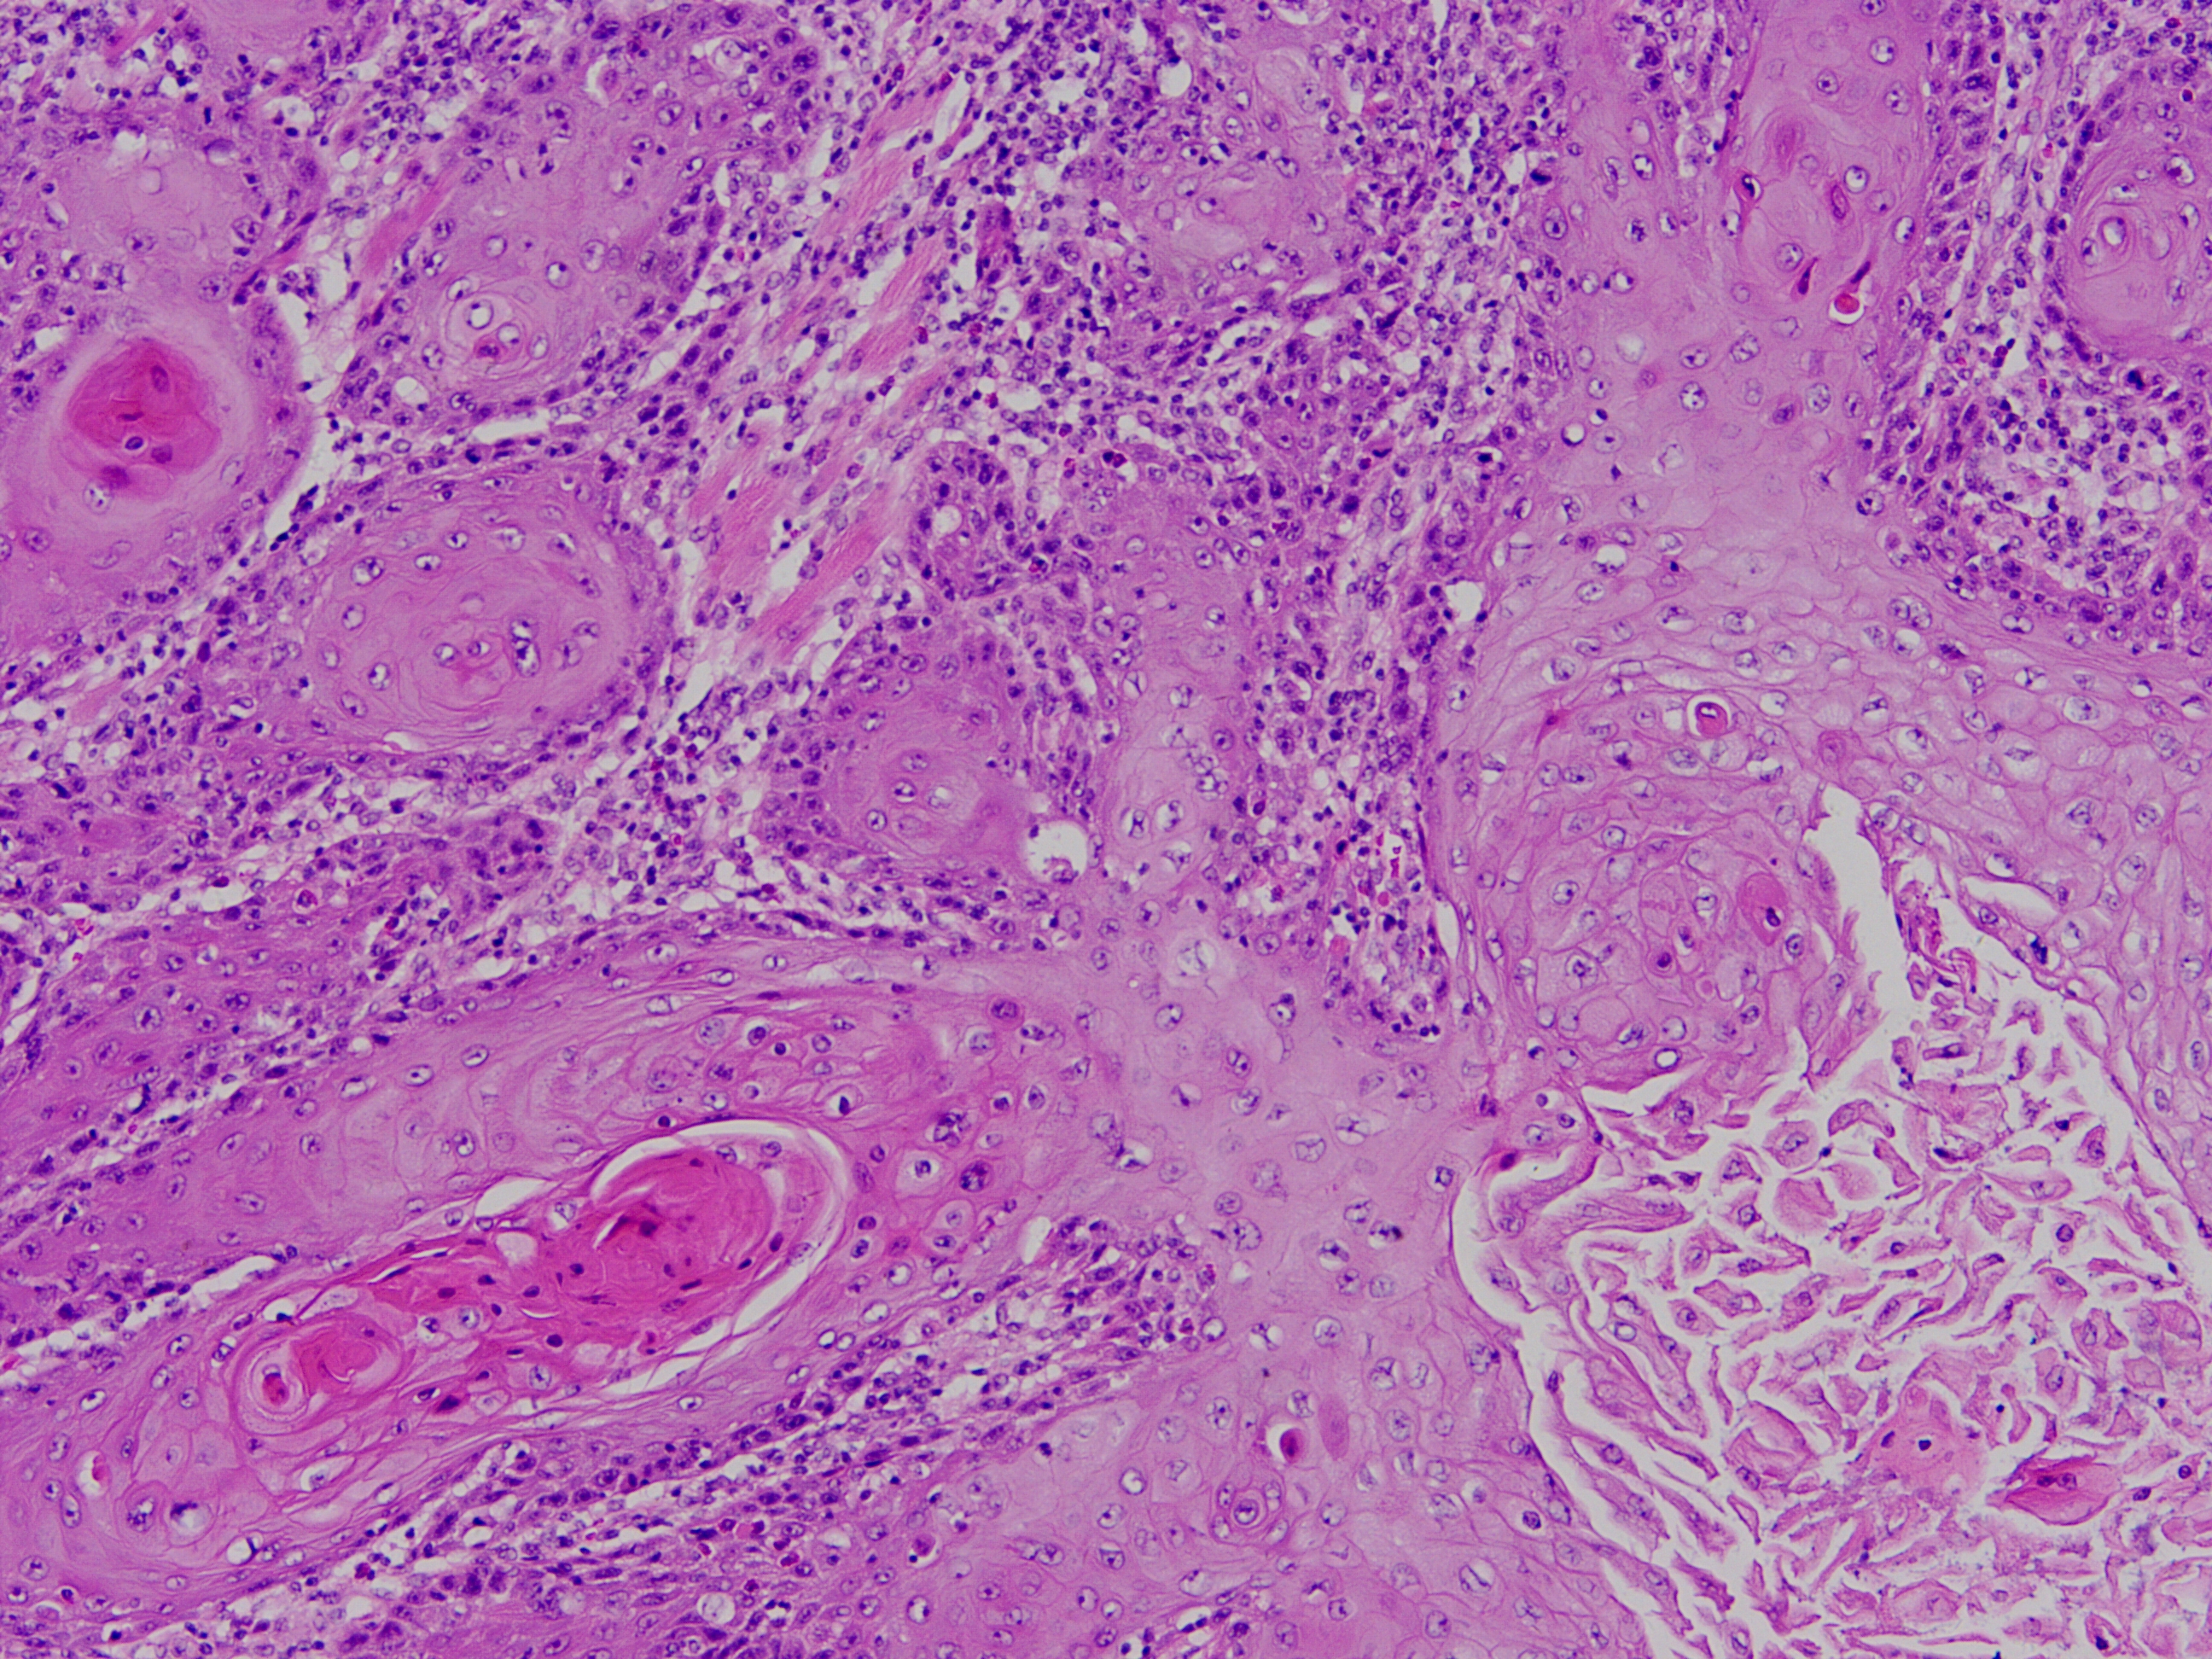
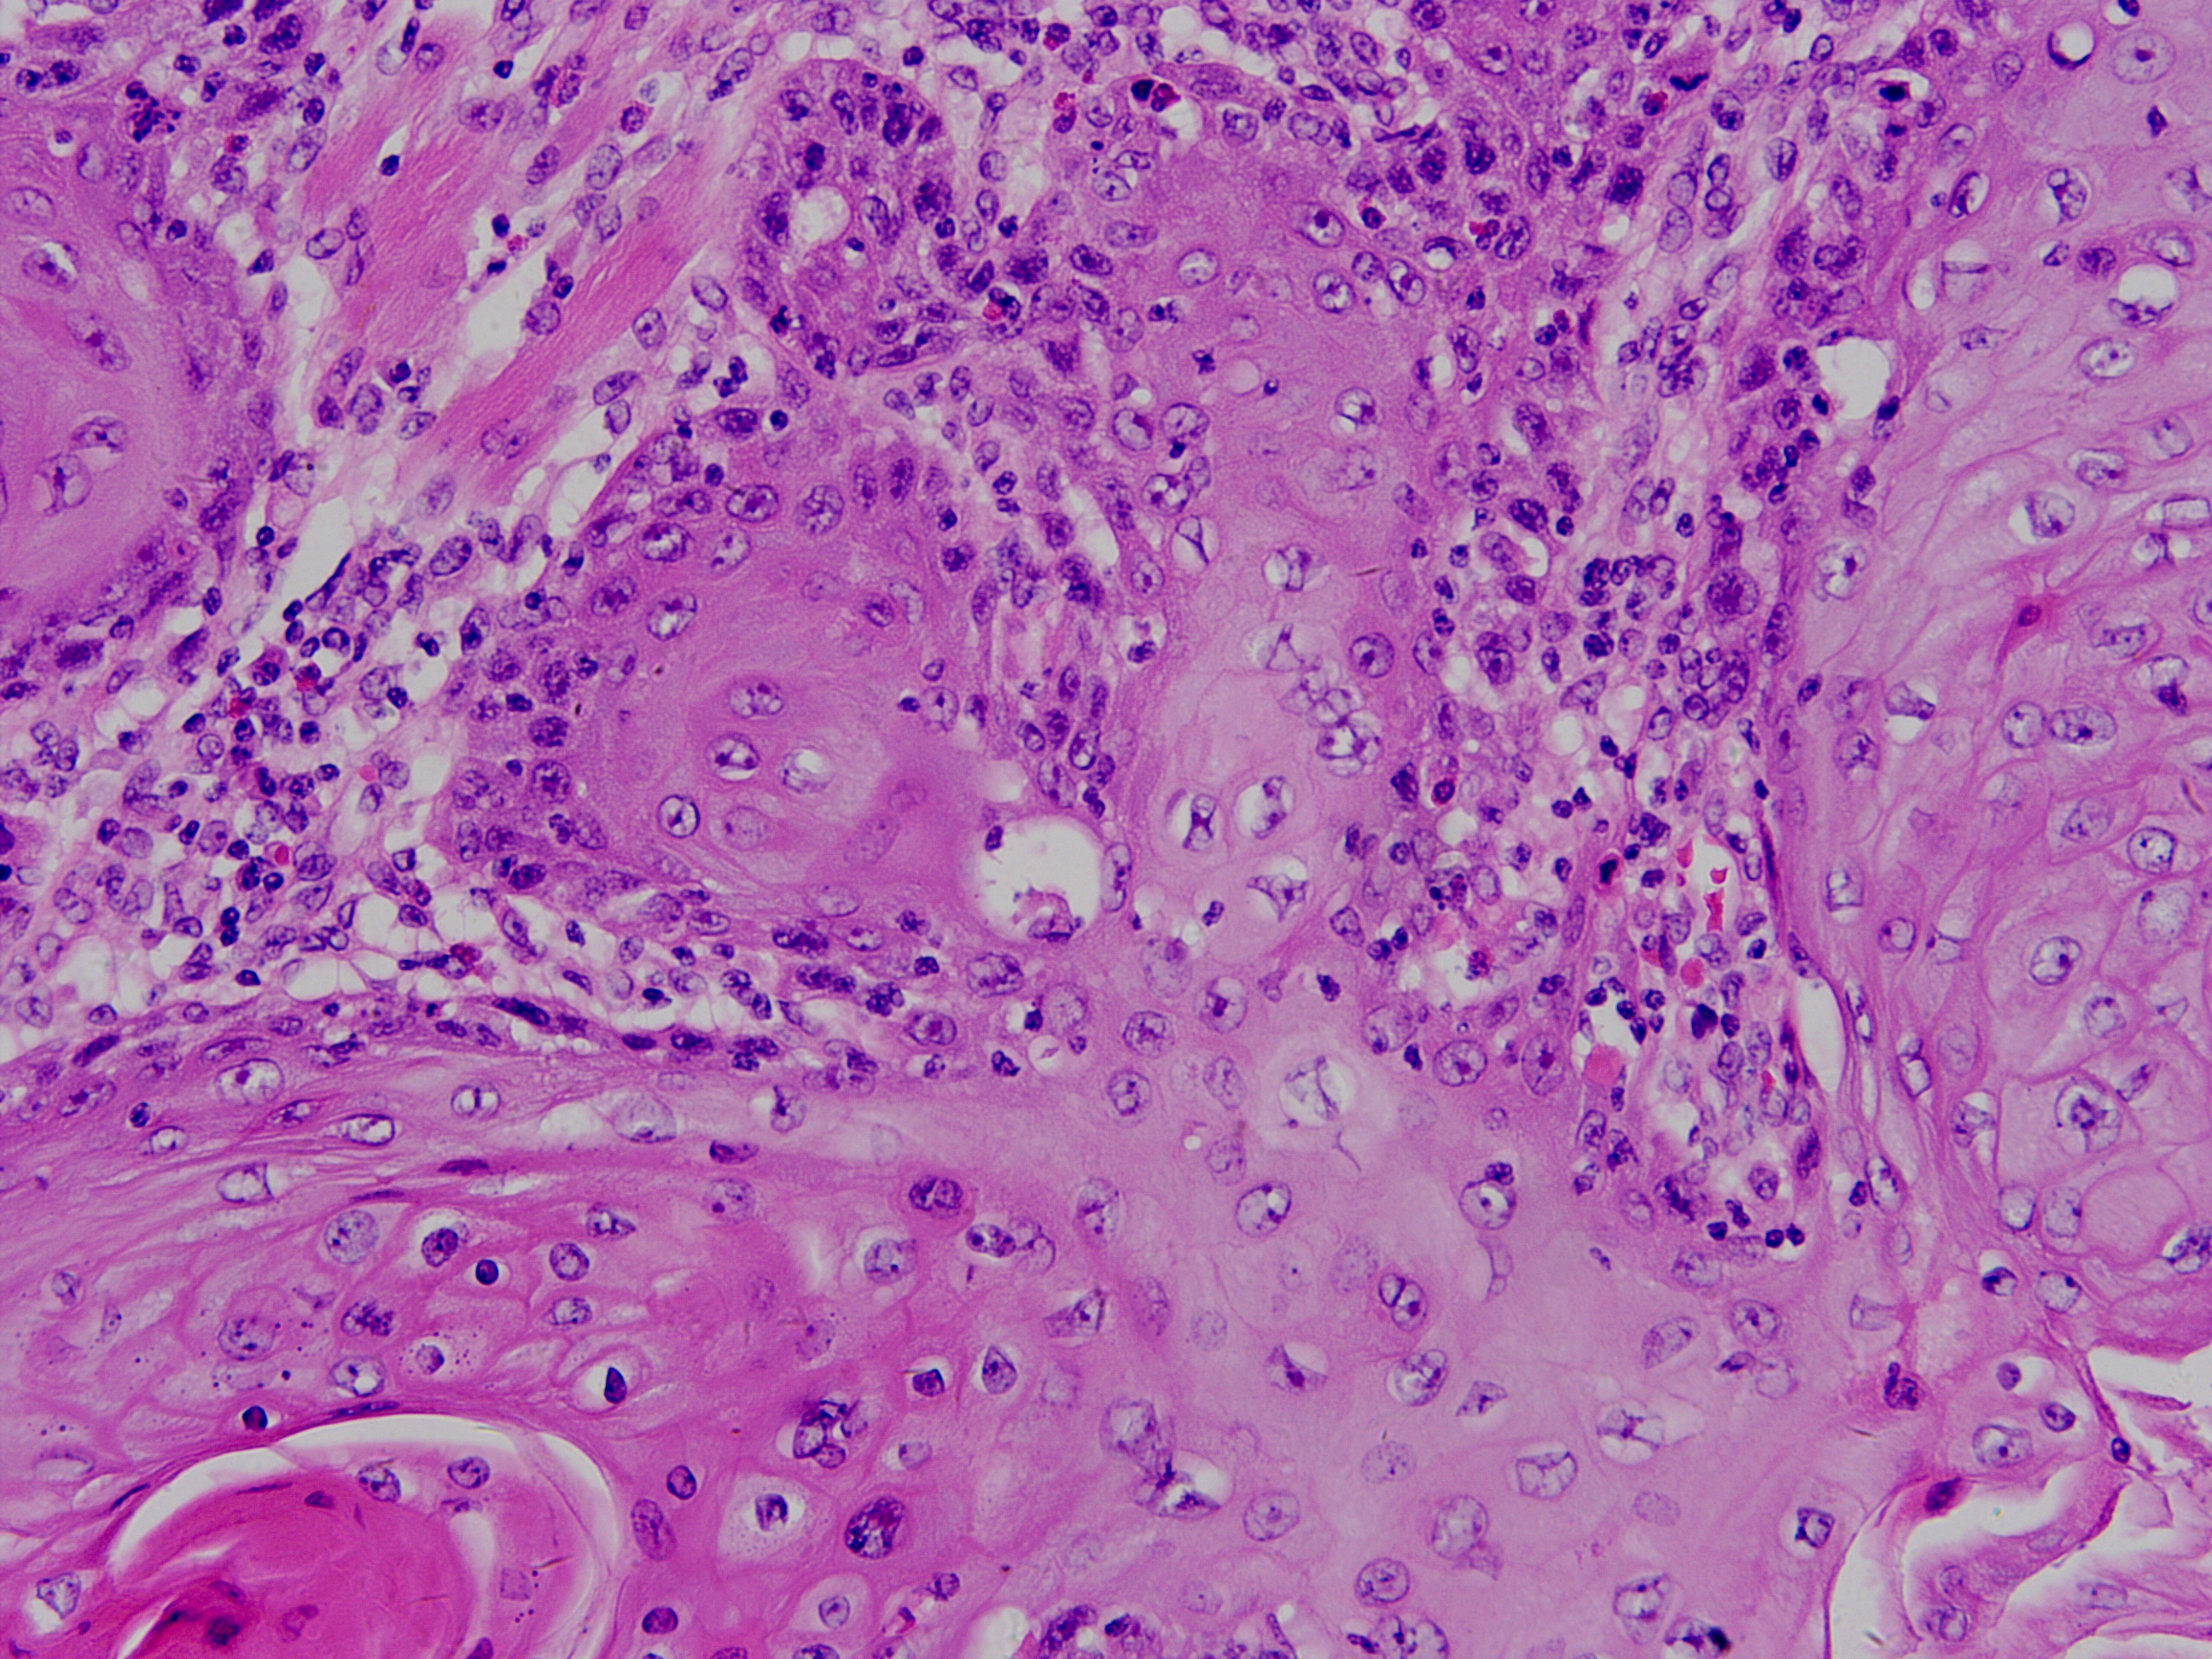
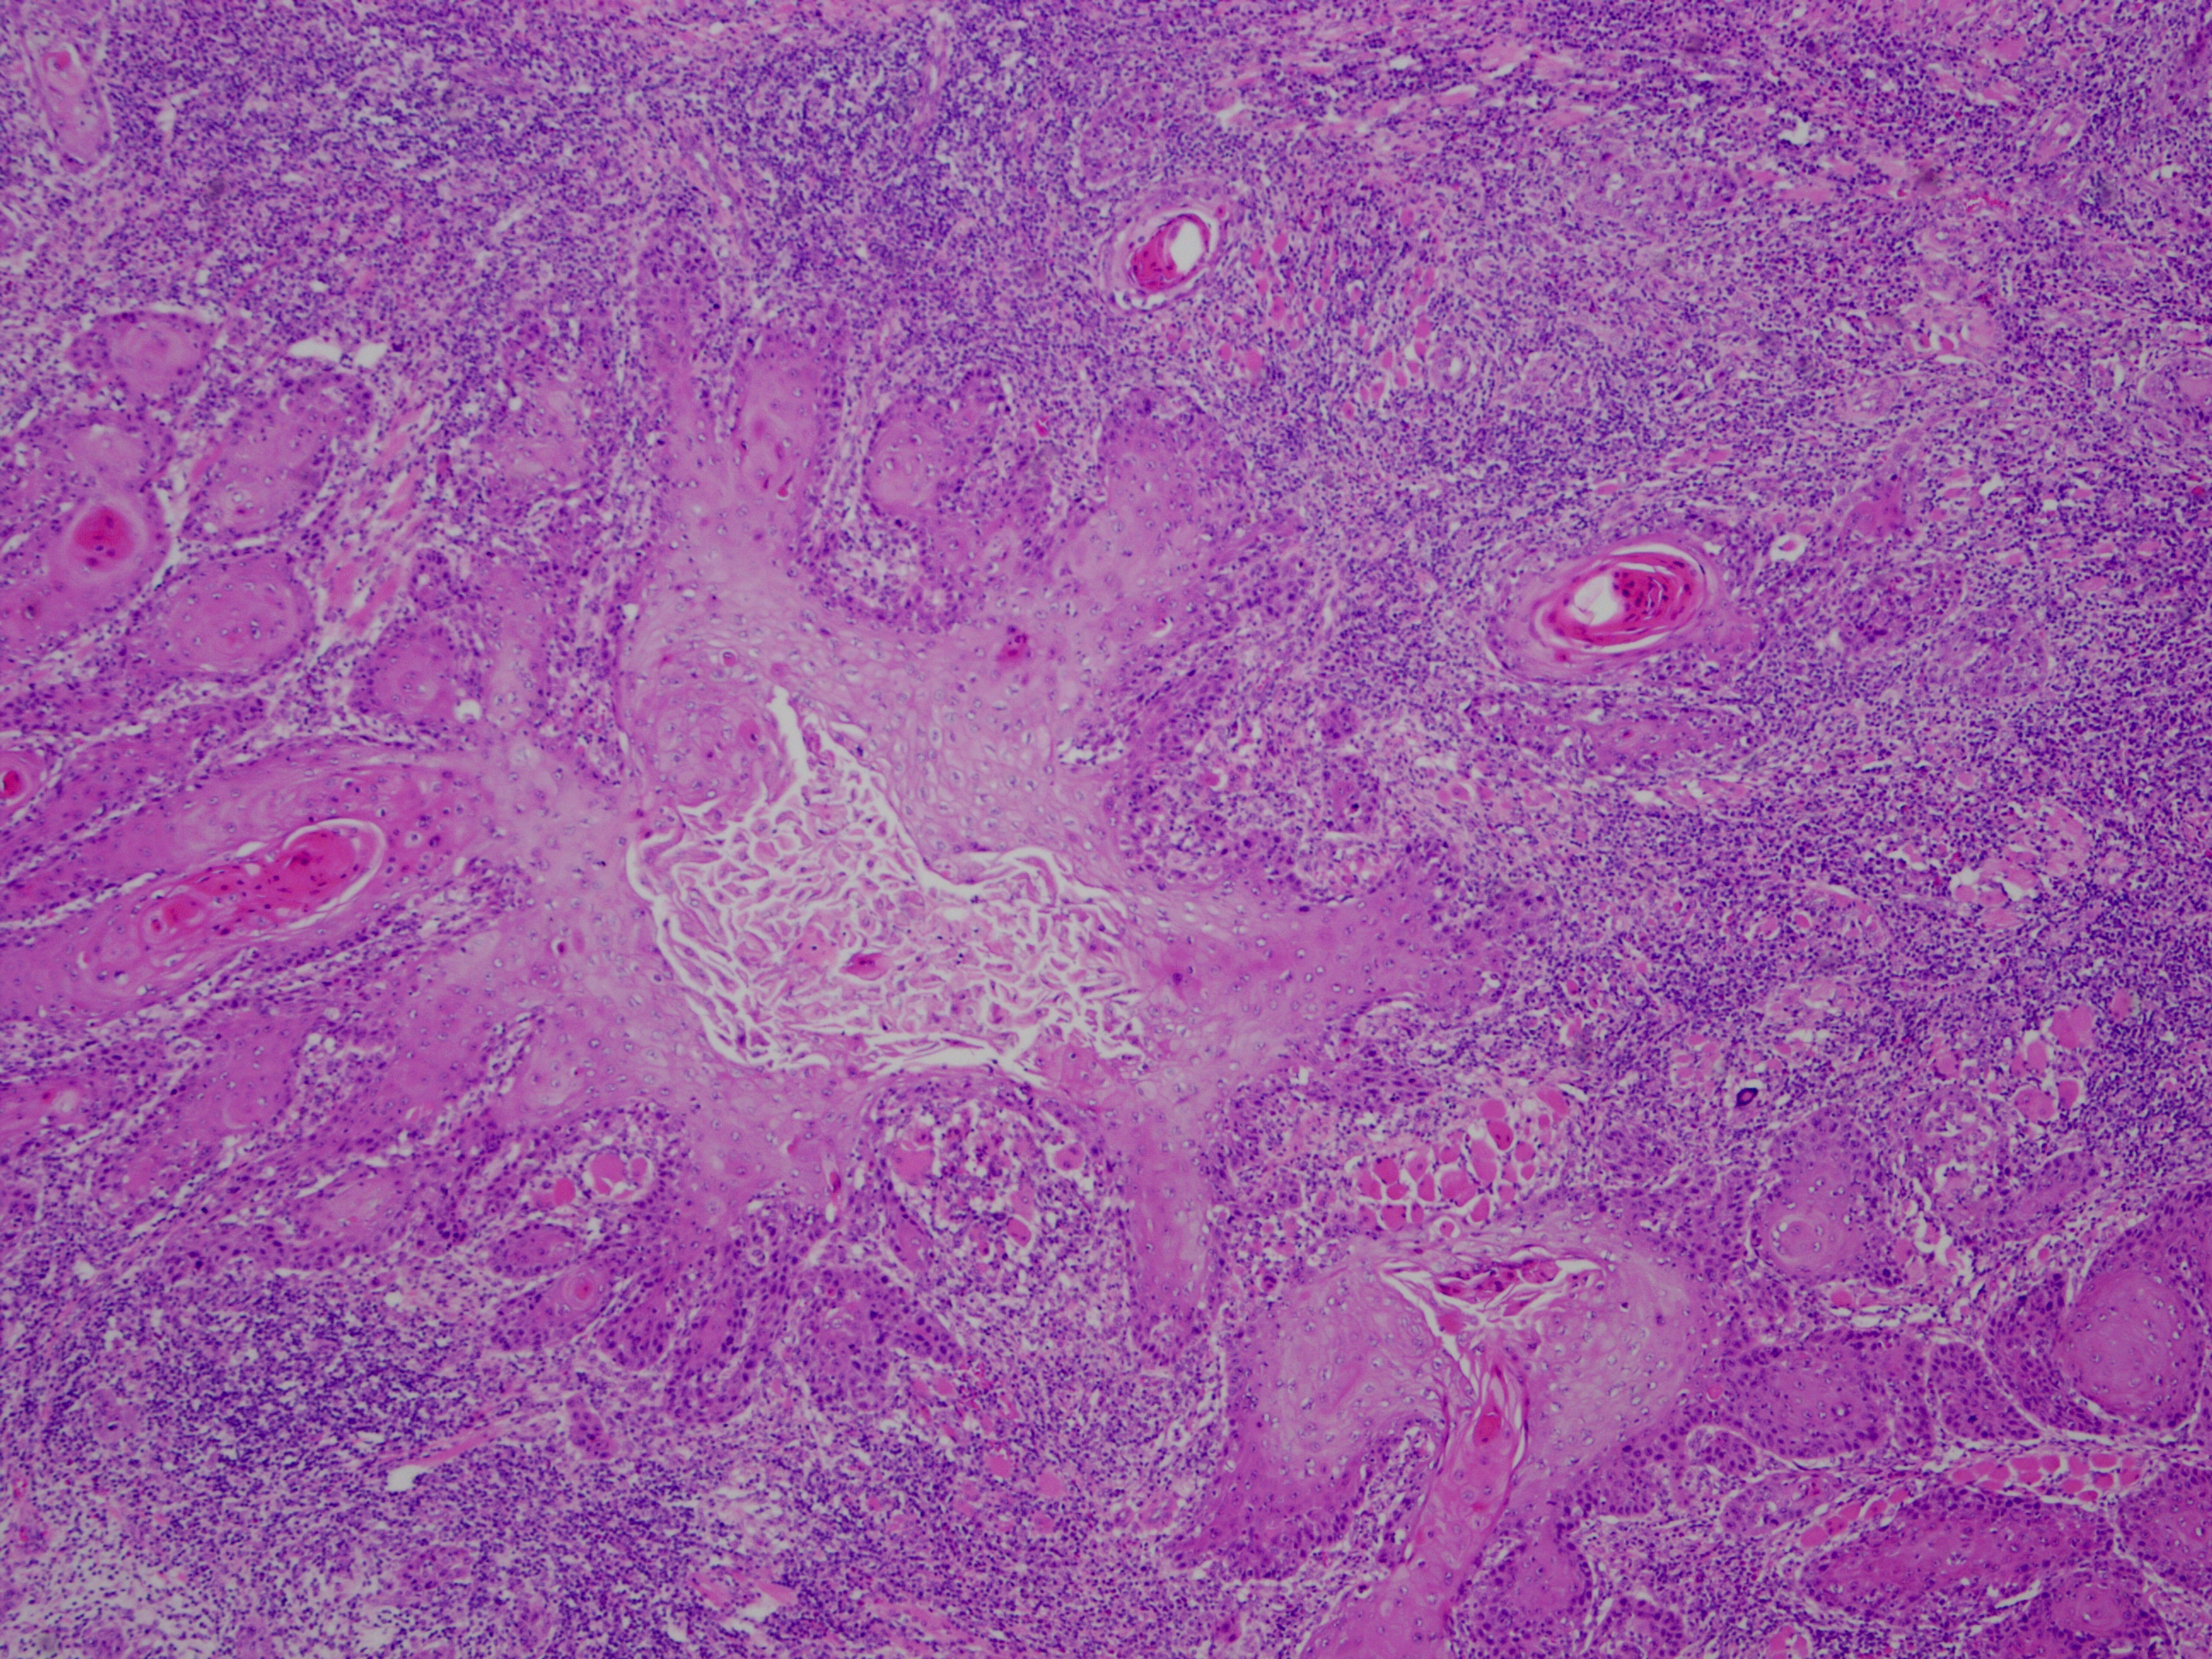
H&E-stained tissue from a patient who had surgery for a lesion of the tongue. The photos show the tumor core at original magnifications of x100, x200 and x40, in that order.
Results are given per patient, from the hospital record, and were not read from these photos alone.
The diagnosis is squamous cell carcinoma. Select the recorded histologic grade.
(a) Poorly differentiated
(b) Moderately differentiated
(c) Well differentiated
Moderately differentiated (option b).
Recorded findings include metastasis to head and neck lymph nodes. The record shows no perineural invasion (PNI) or vascular invasion. The surgical margin was negative.